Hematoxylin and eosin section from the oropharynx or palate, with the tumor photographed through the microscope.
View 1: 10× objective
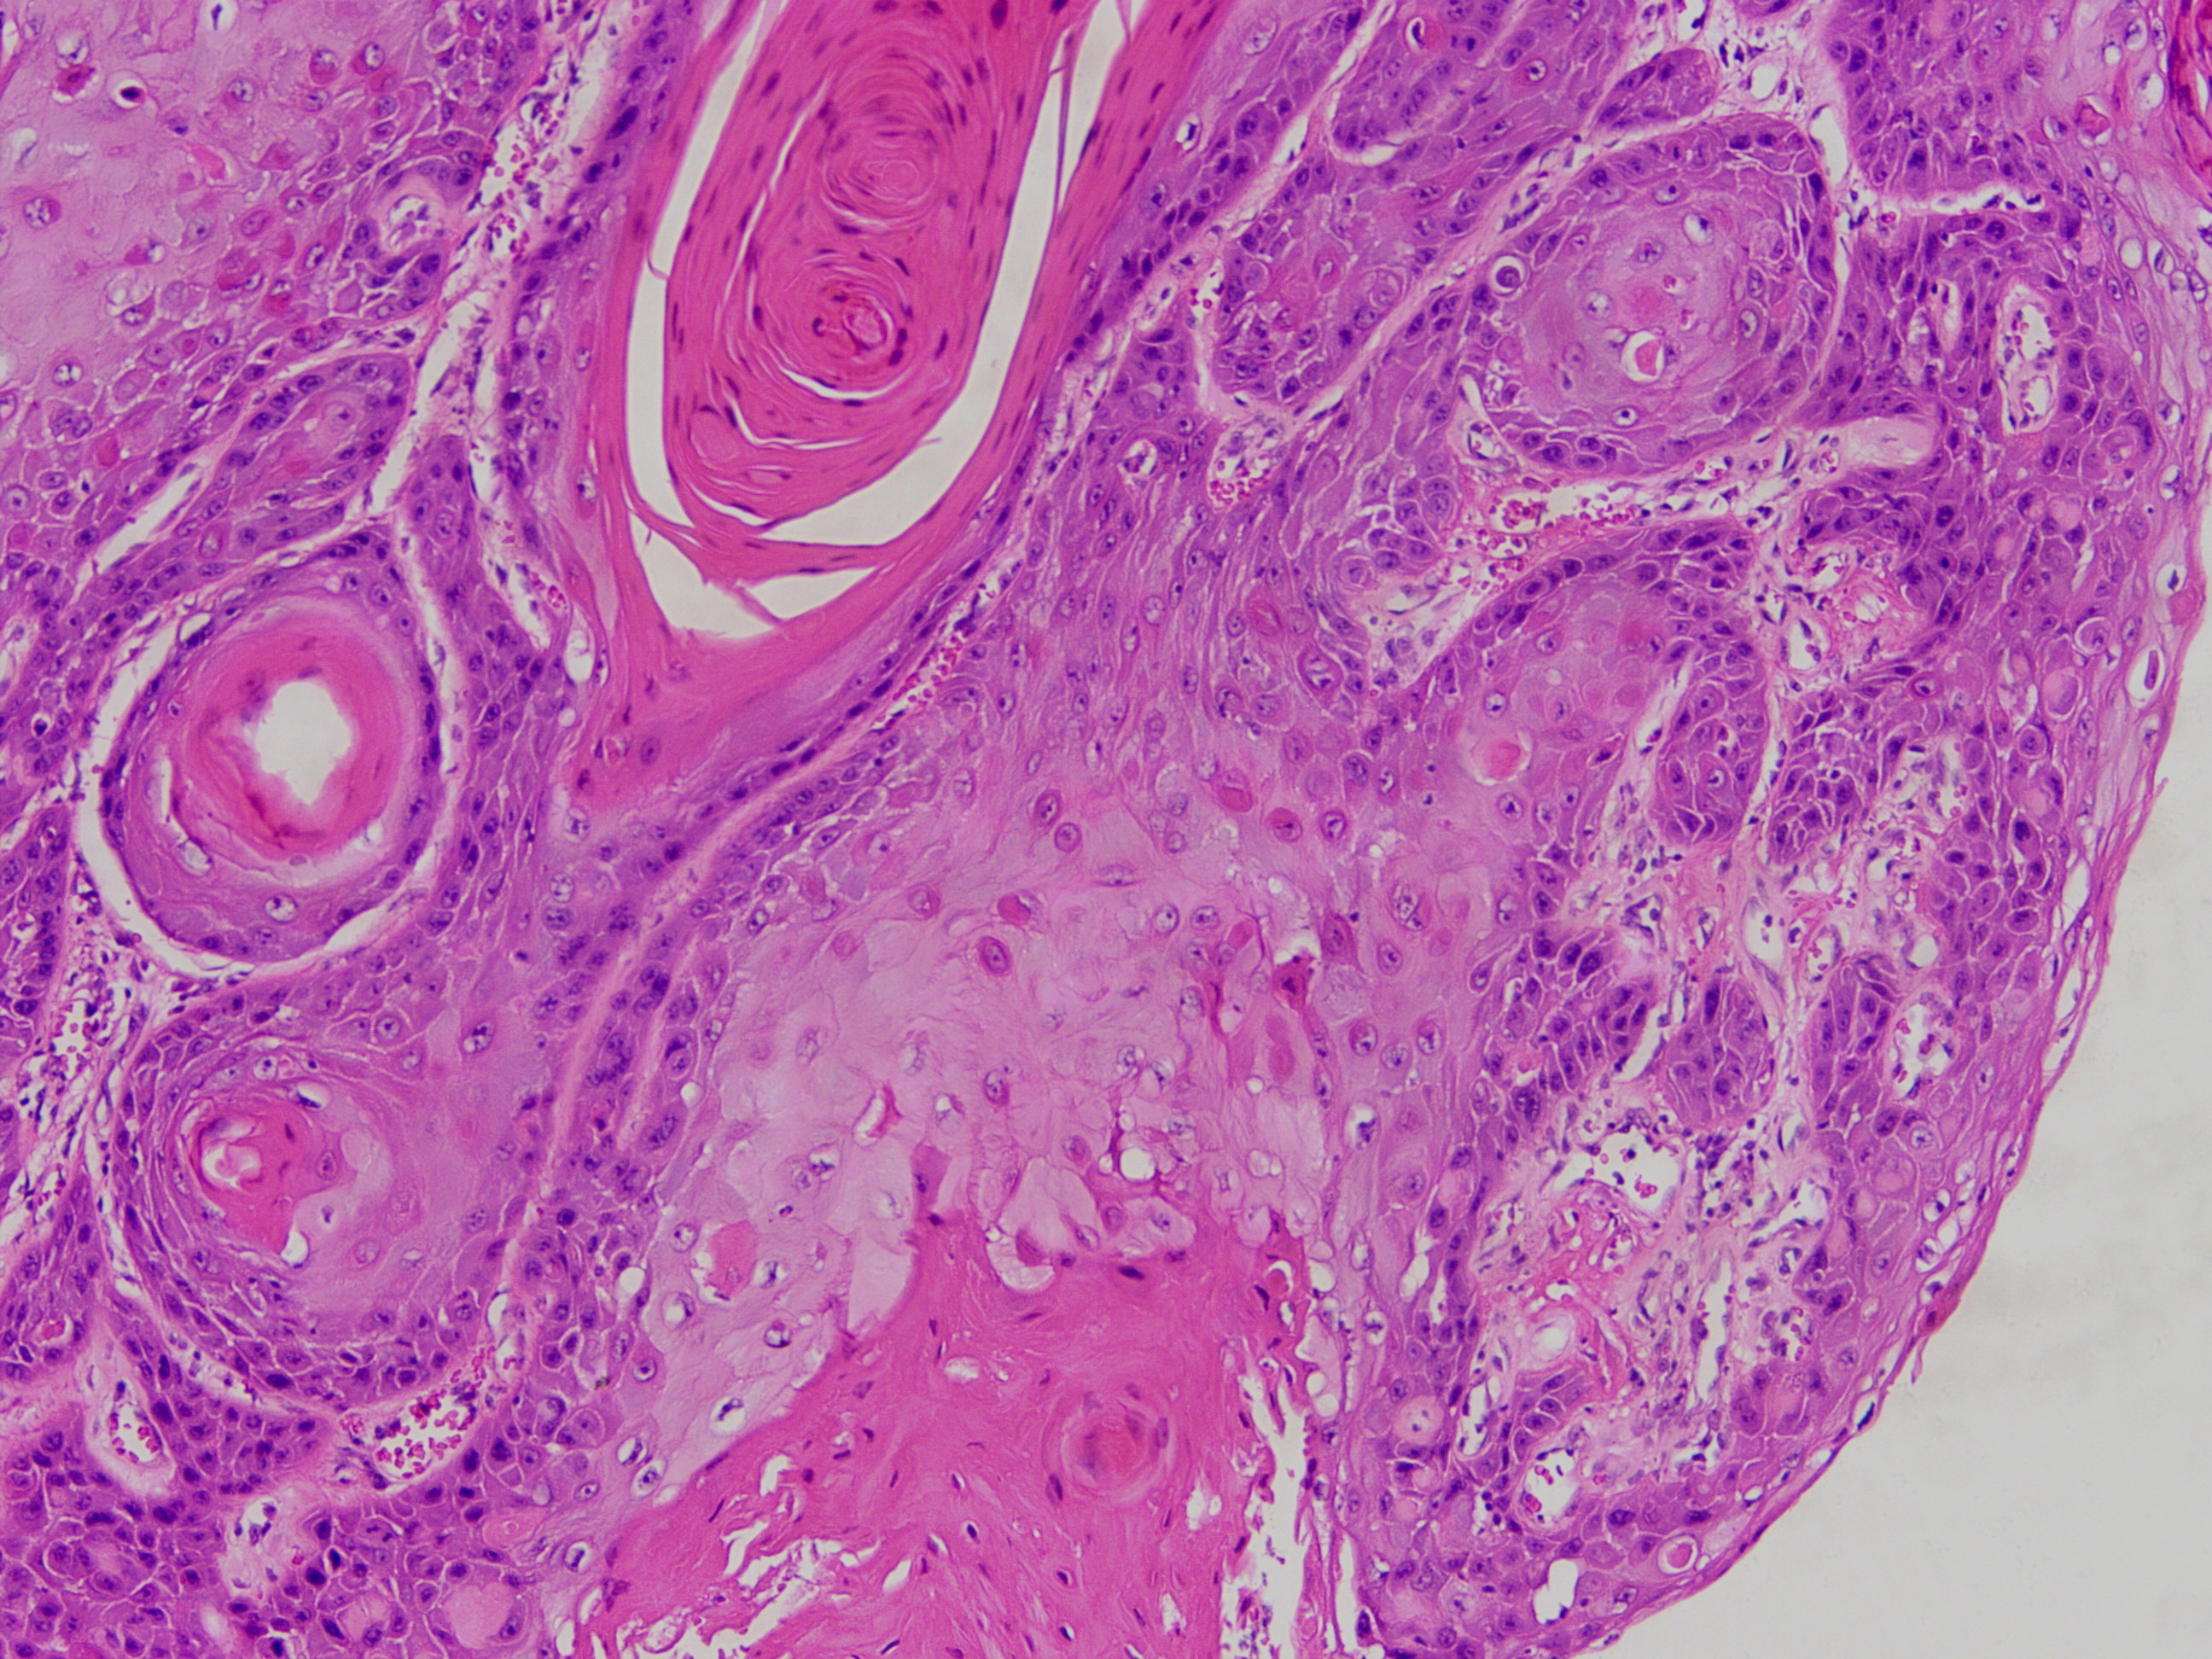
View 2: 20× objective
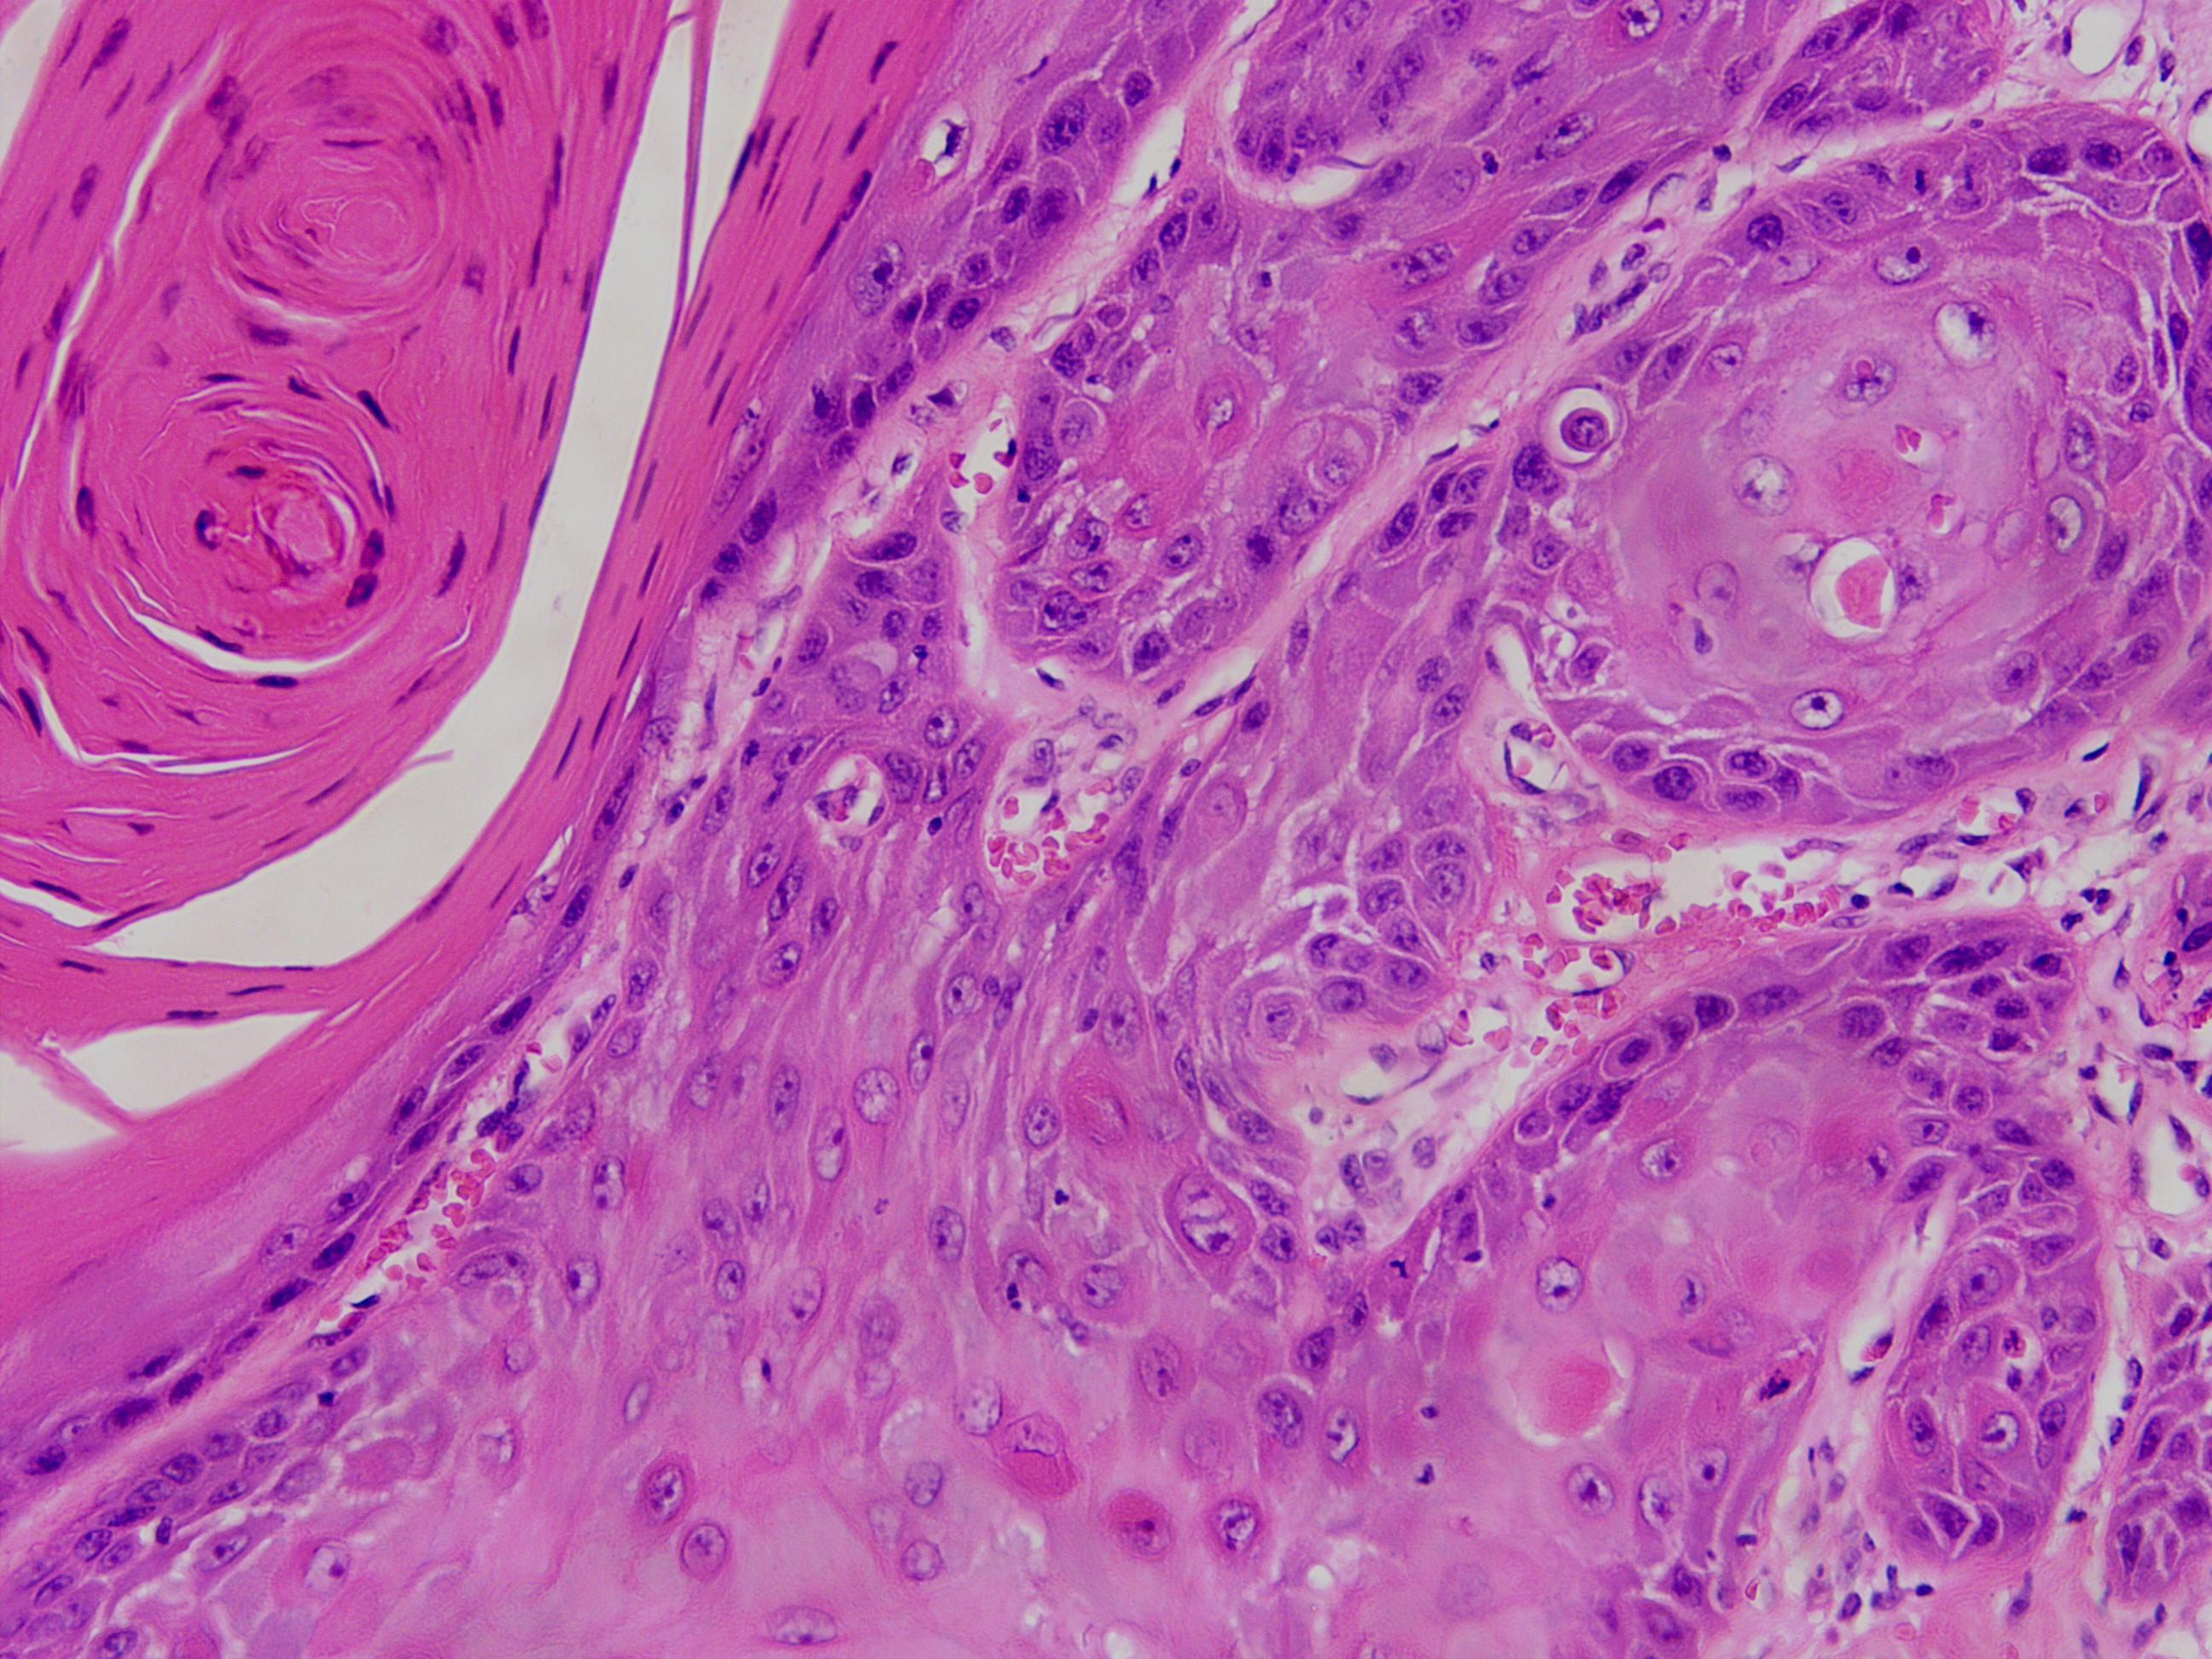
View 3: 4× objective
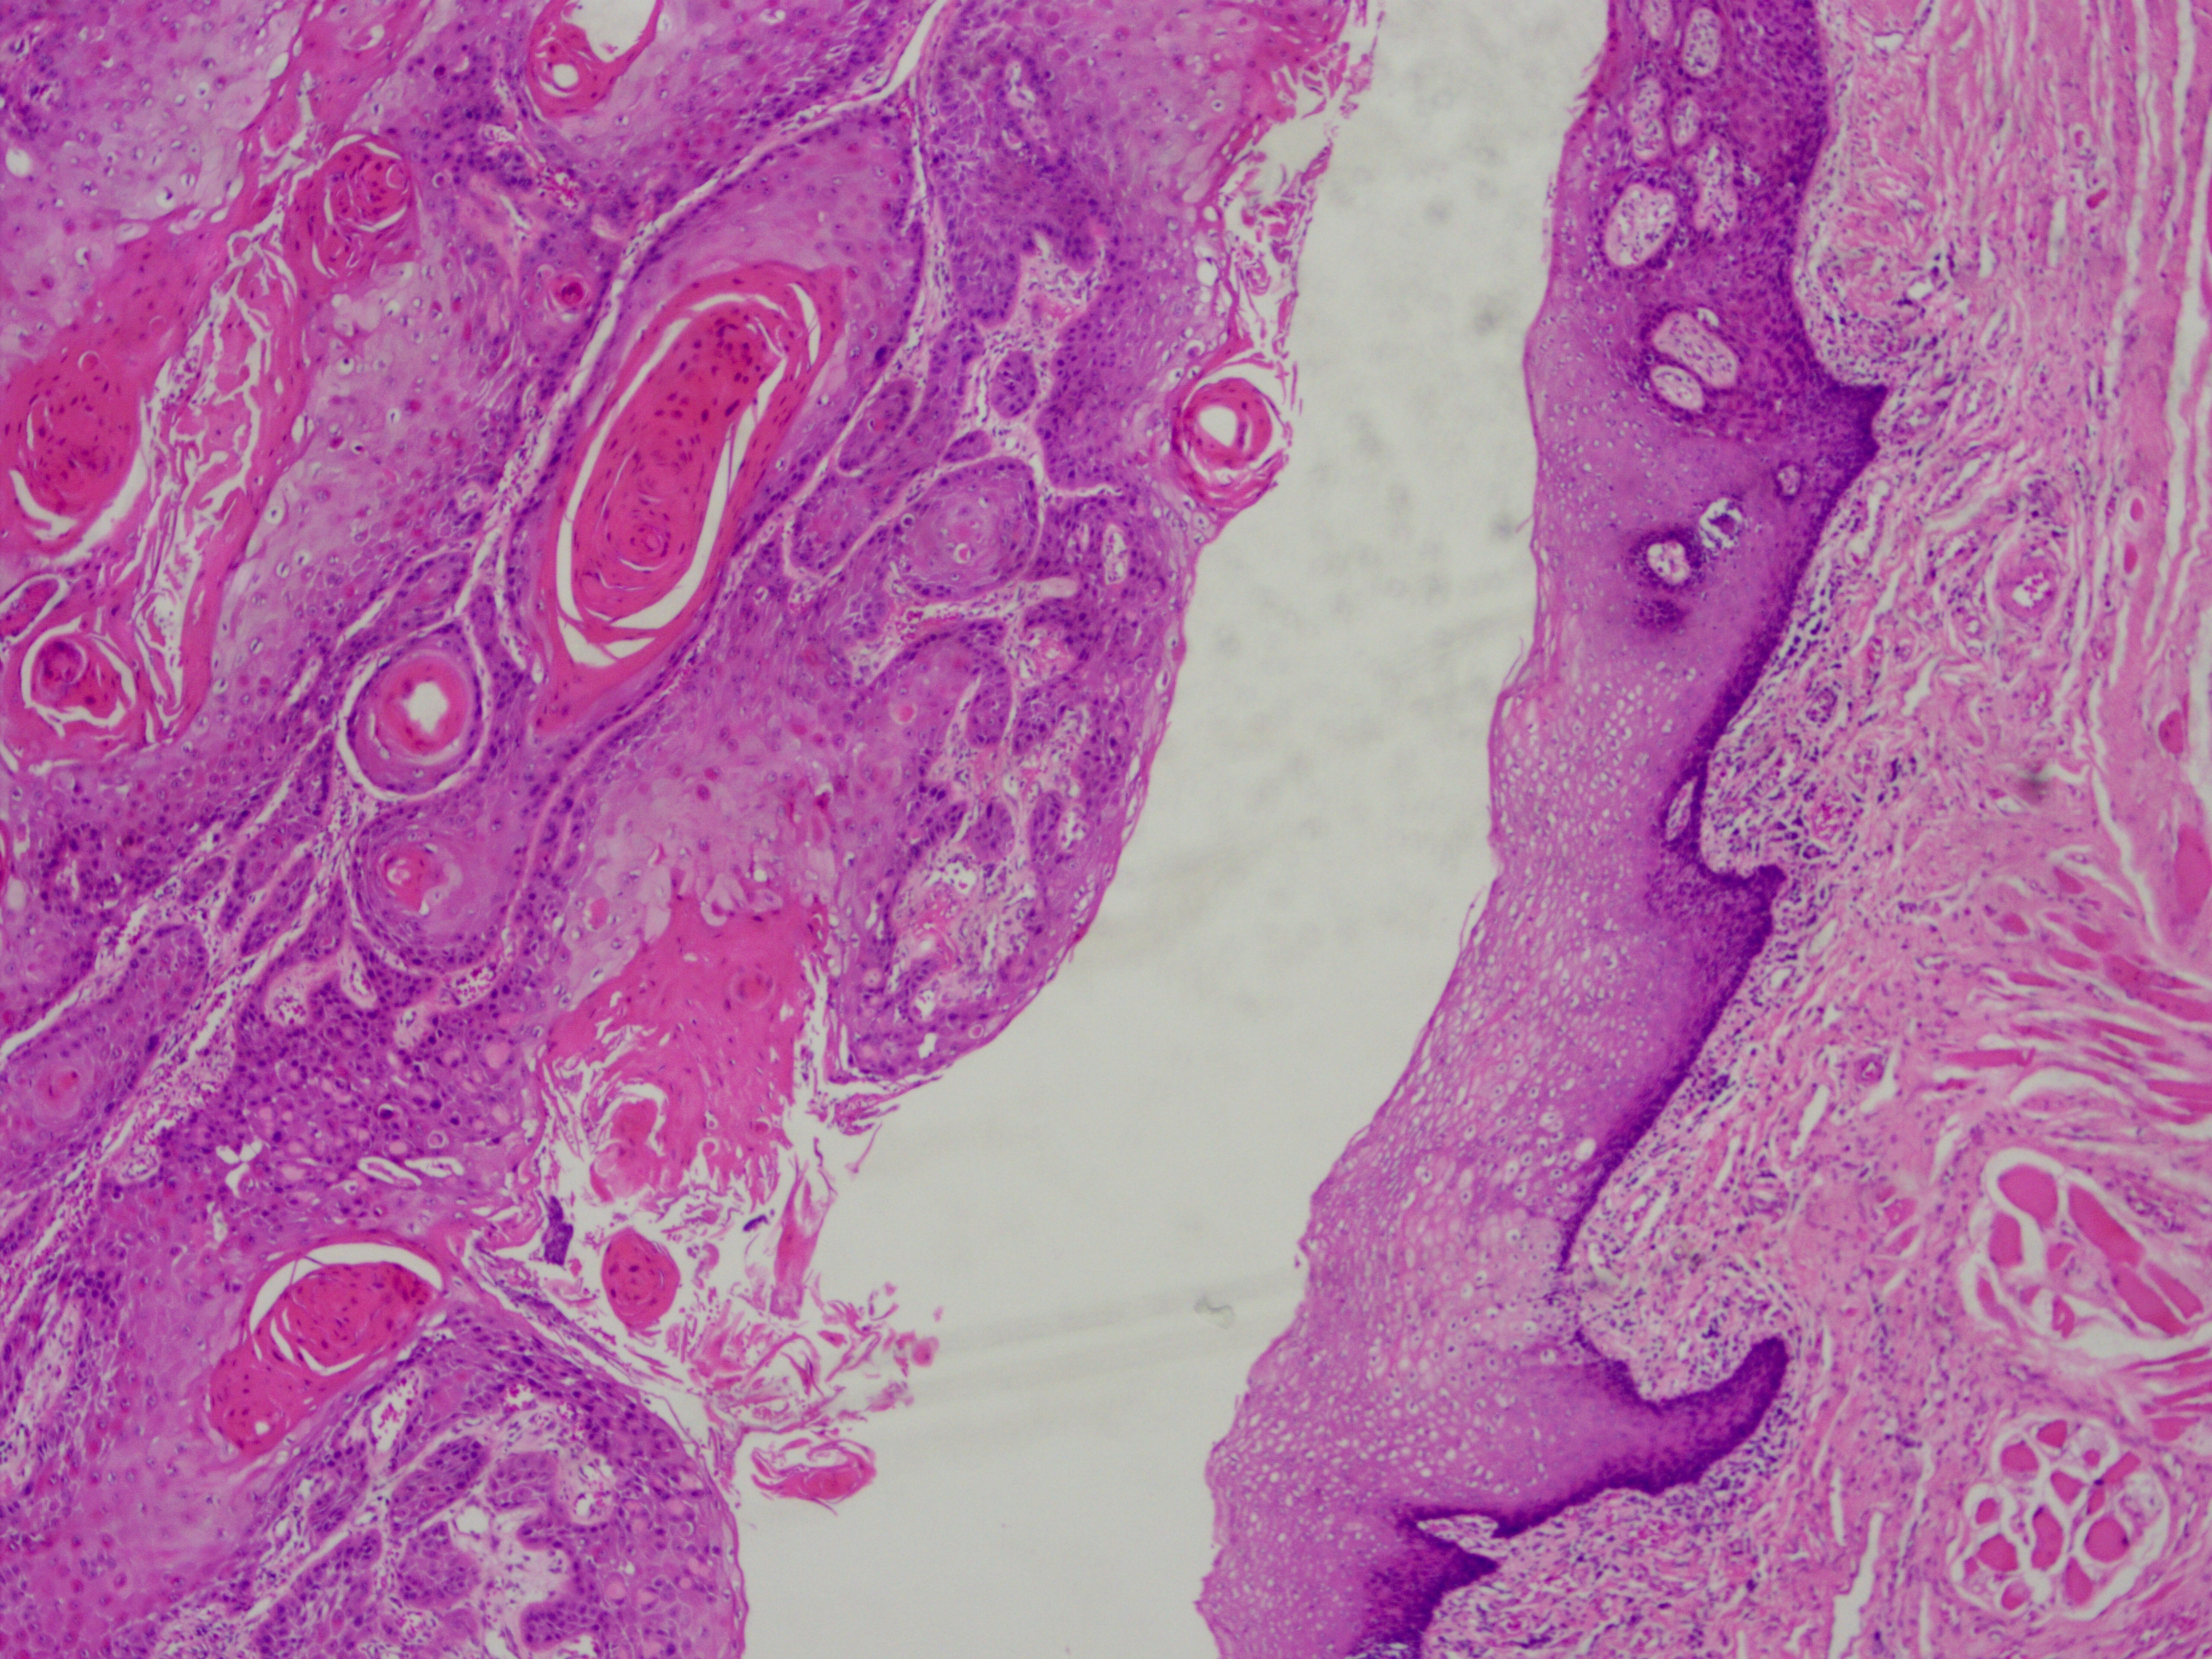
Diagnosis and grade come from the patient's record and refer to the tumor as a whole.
The diagnosis is squamous cell carcinoma, well differentiated.